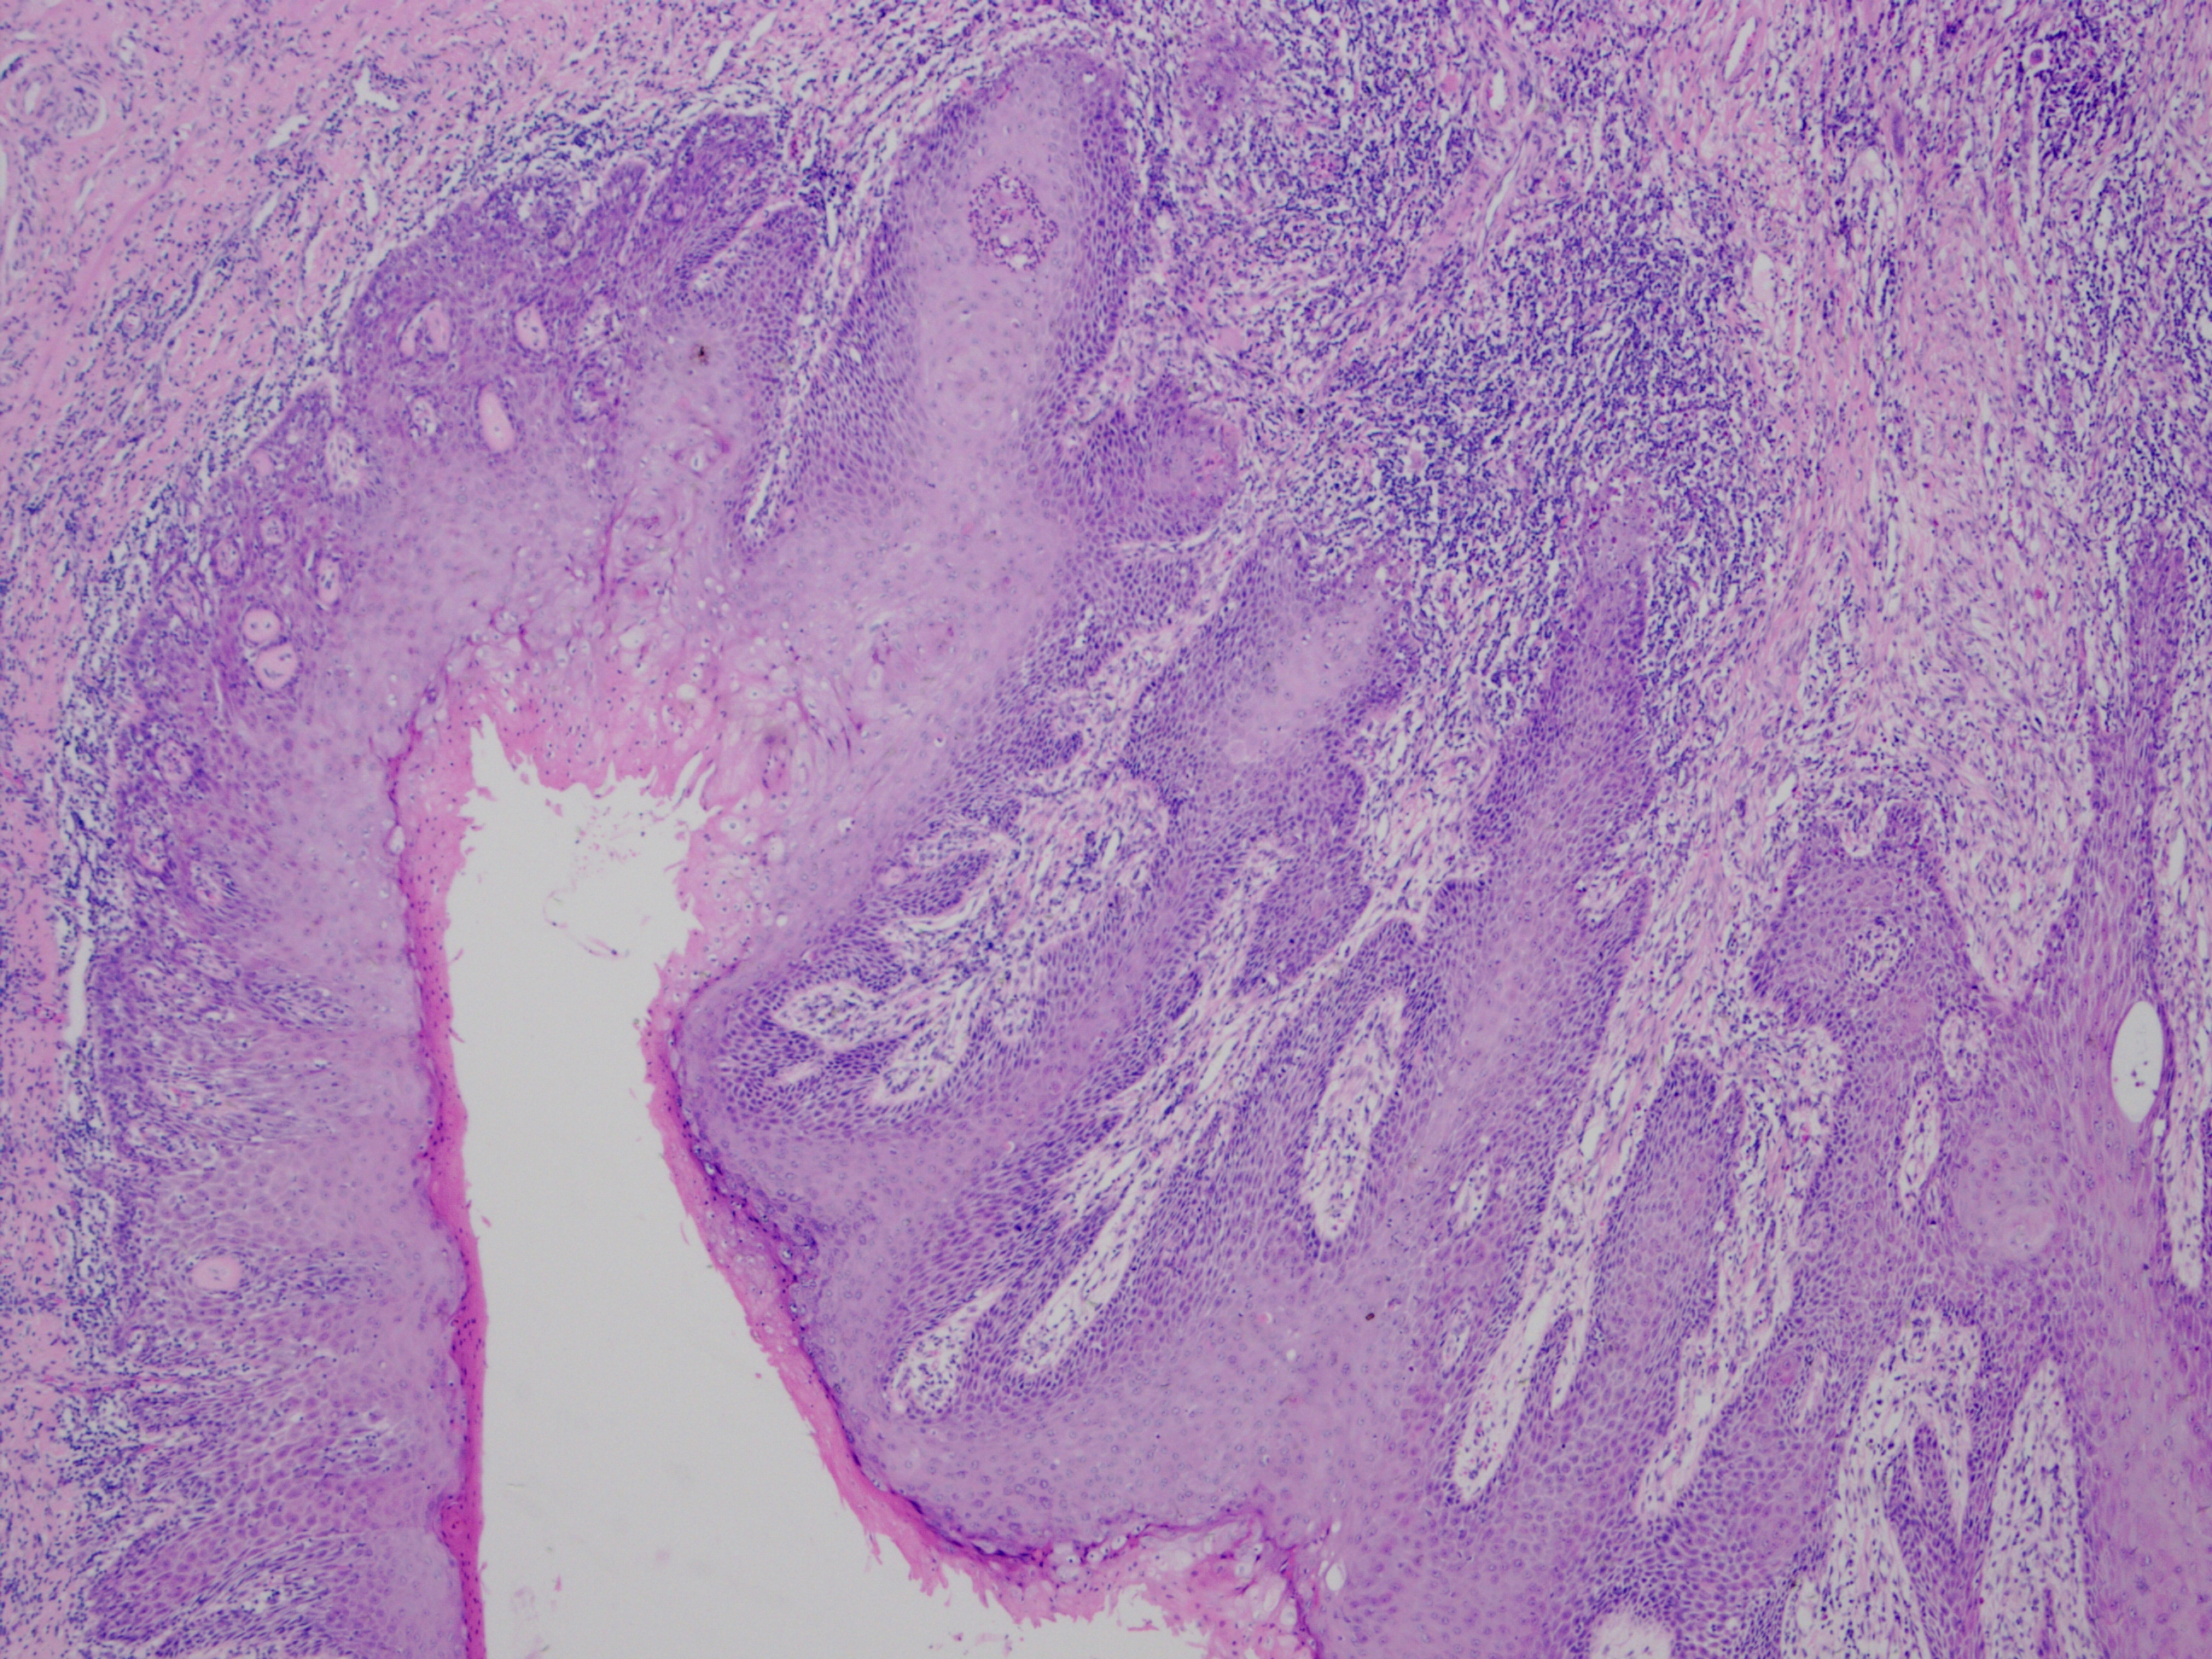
View 1: ×40.
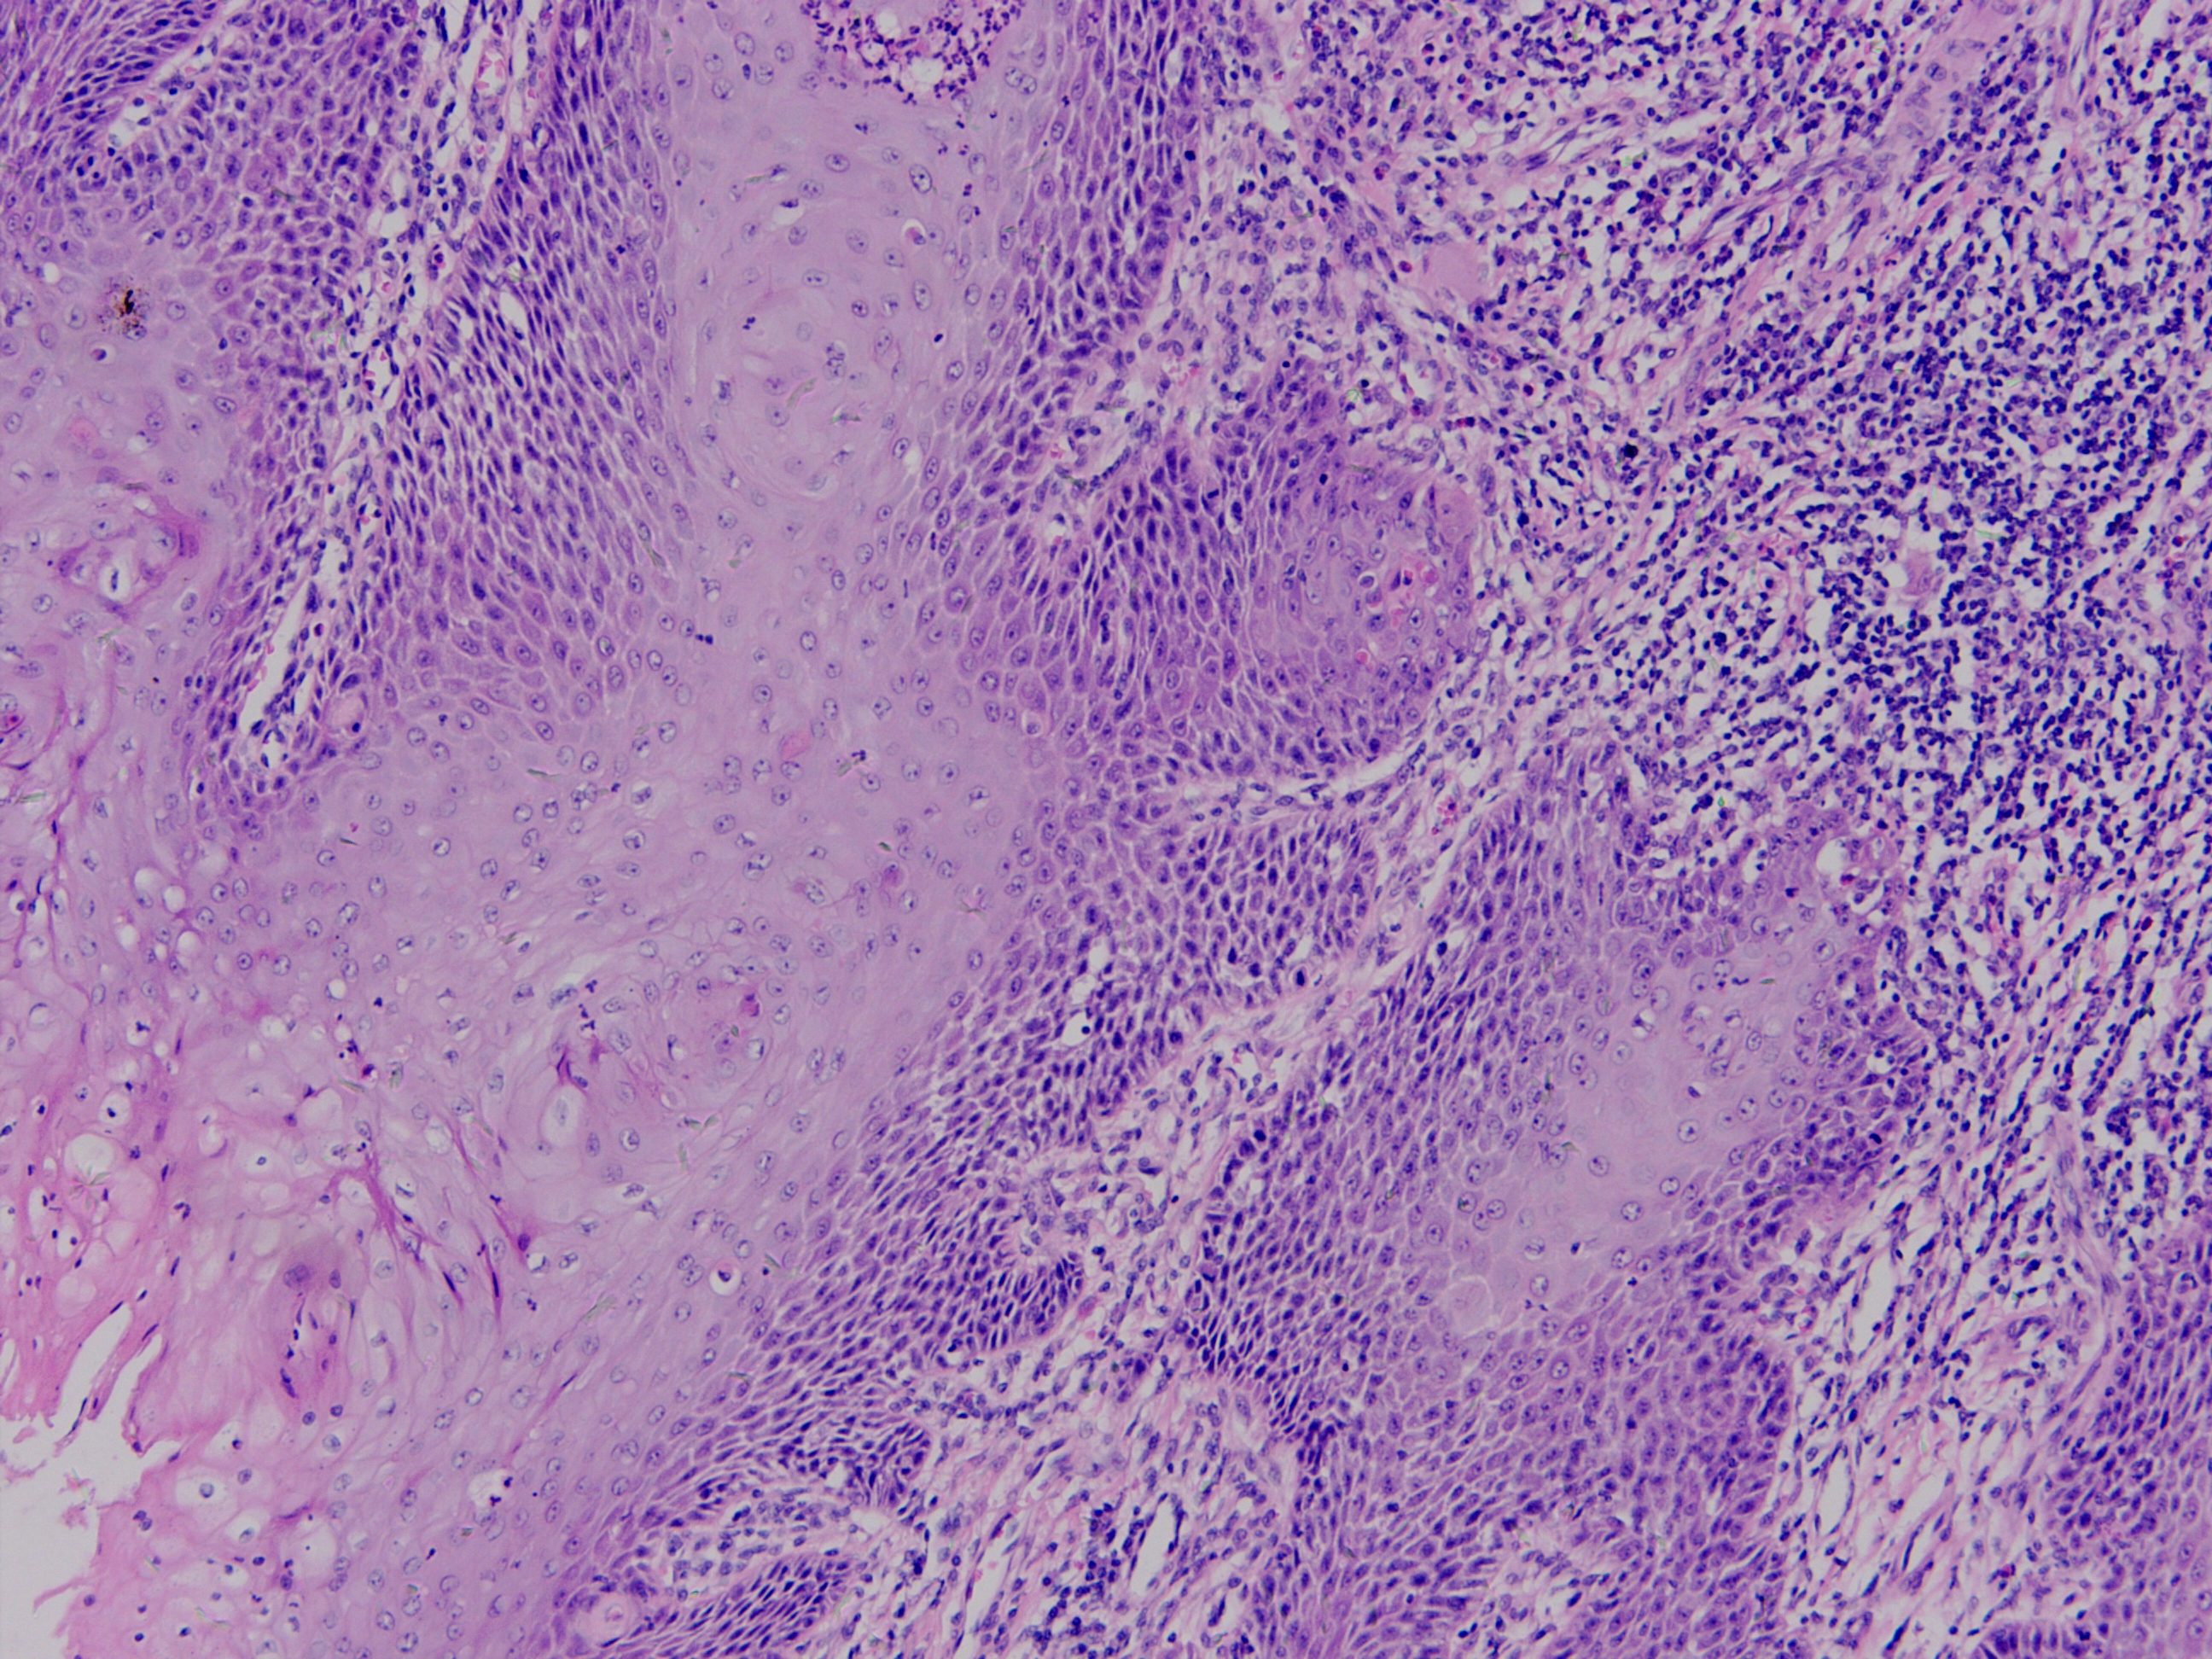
View 2: ×100.
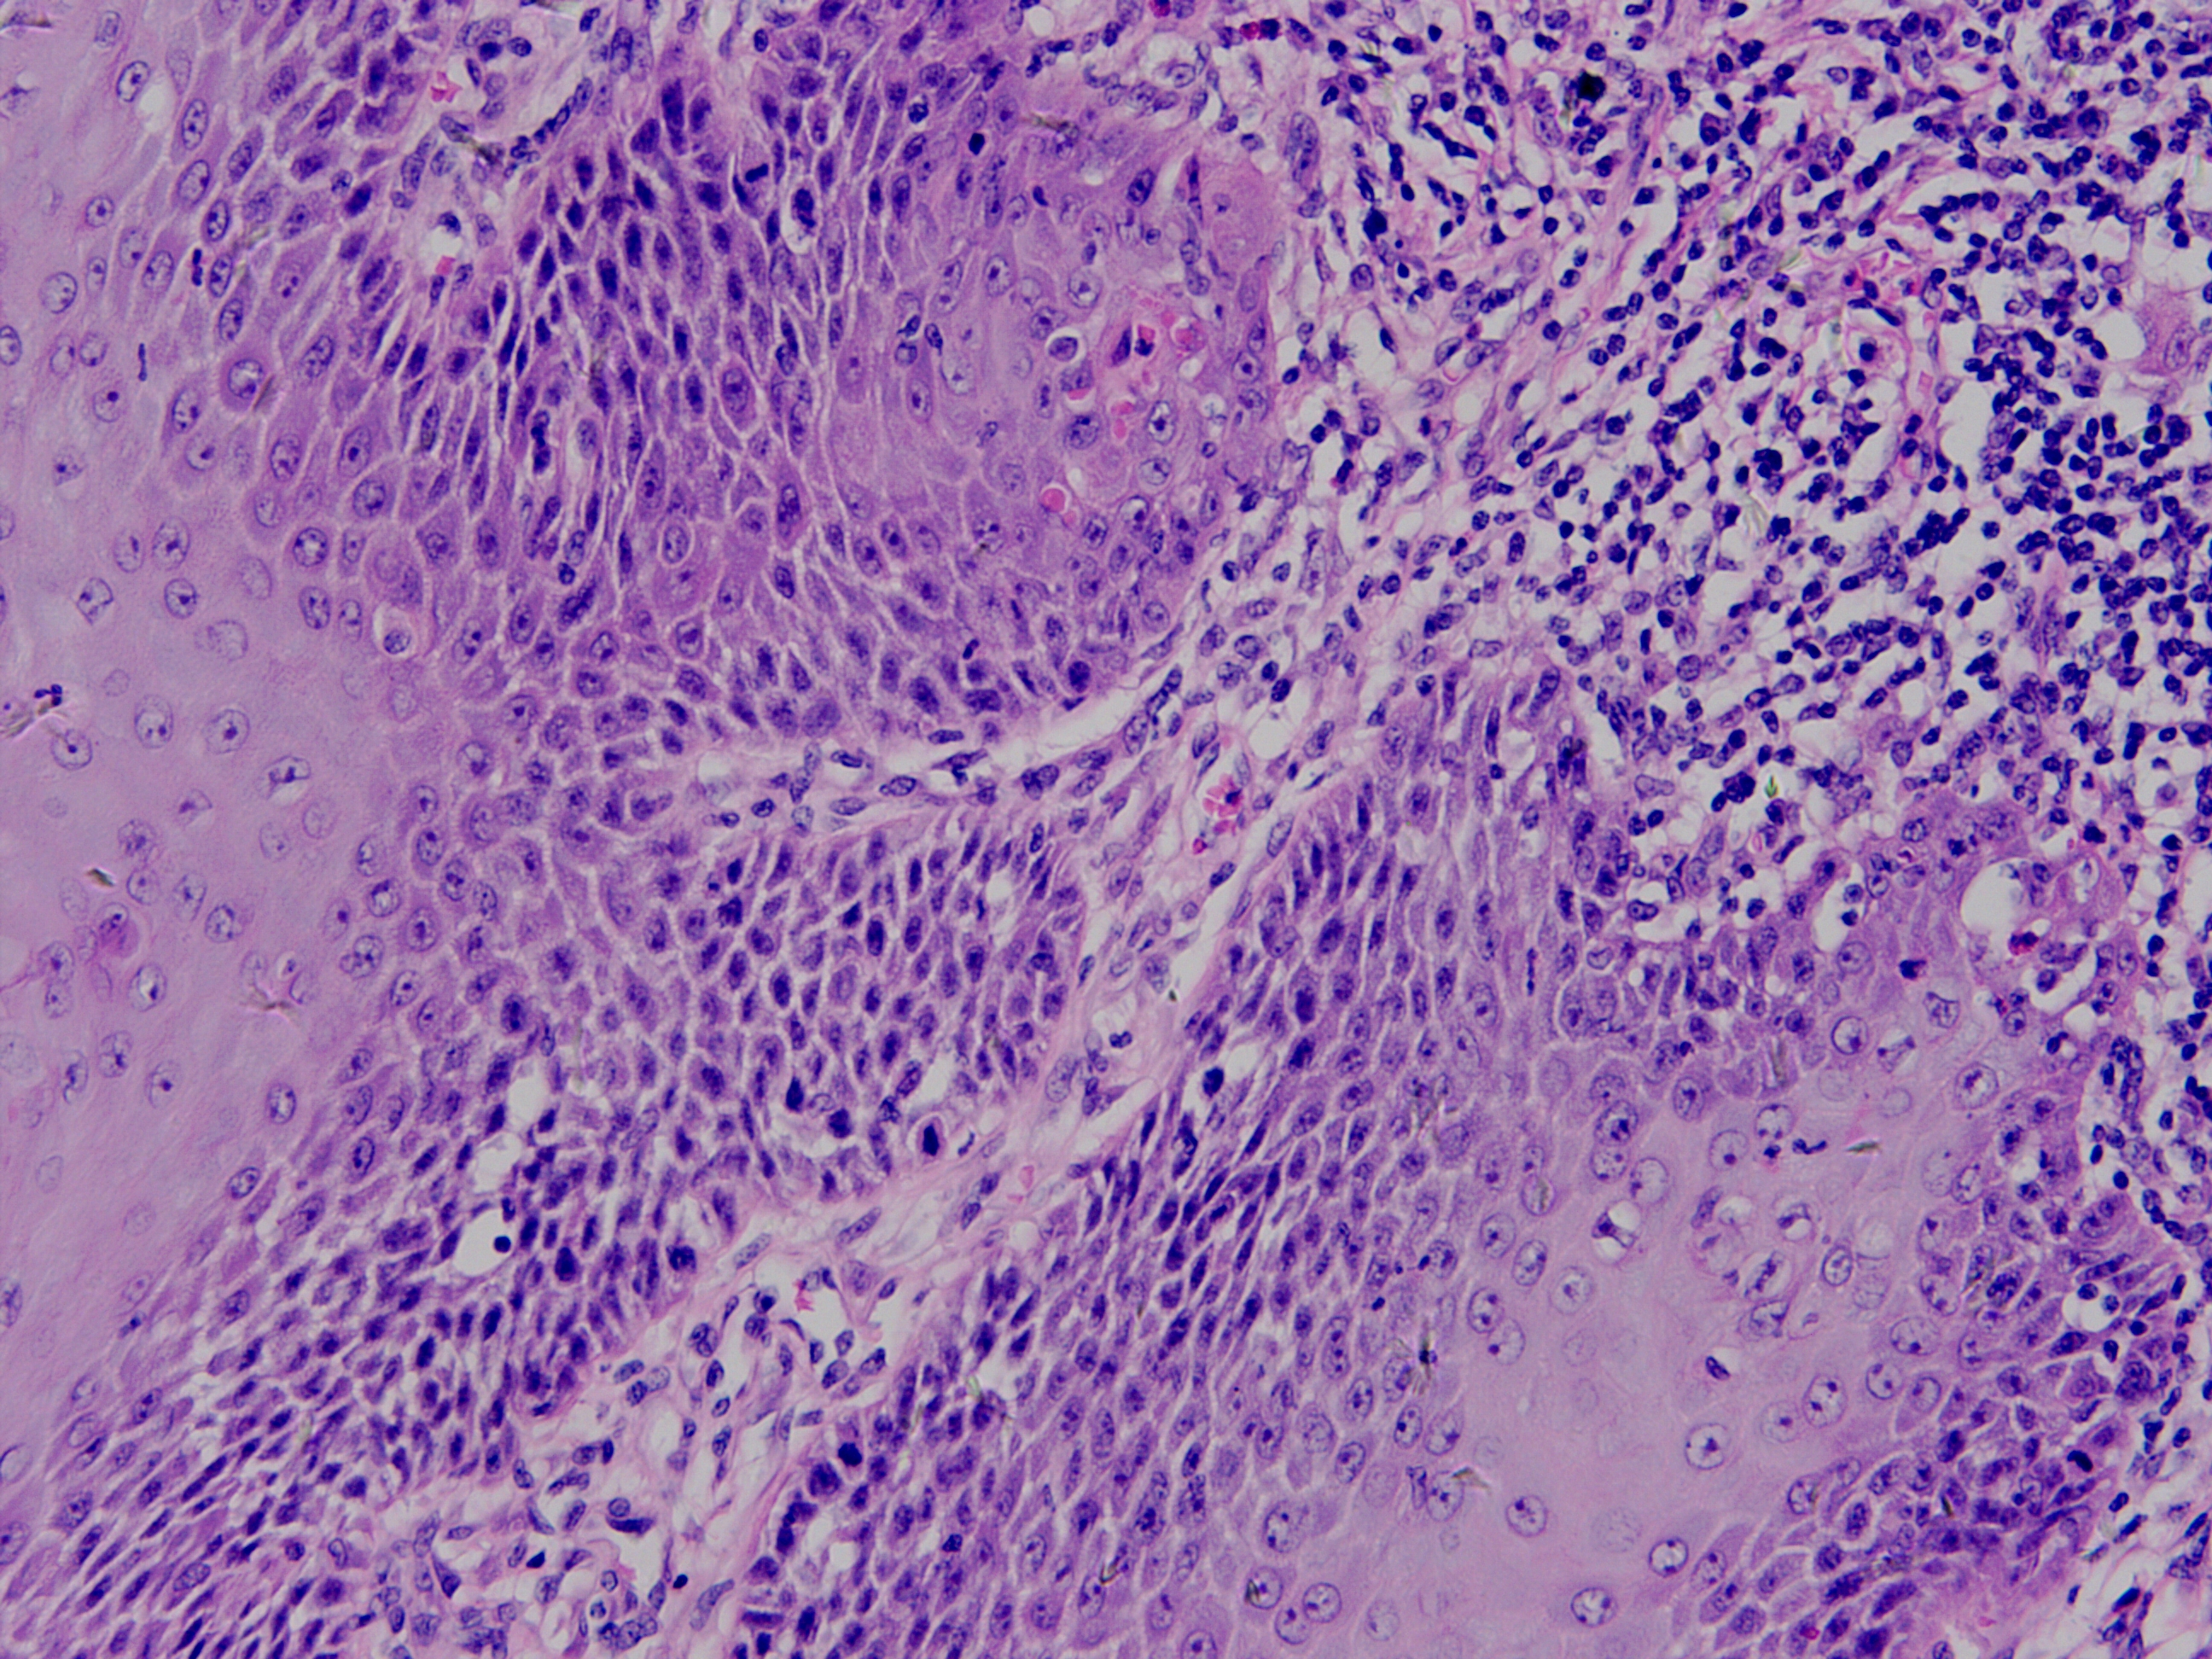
View 3: ×200.
H&E section from the tongue showing the tumor.
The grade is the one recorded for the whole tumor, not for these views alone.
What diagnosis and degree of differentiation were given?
Squamous cell carcinoma, well differentiated.